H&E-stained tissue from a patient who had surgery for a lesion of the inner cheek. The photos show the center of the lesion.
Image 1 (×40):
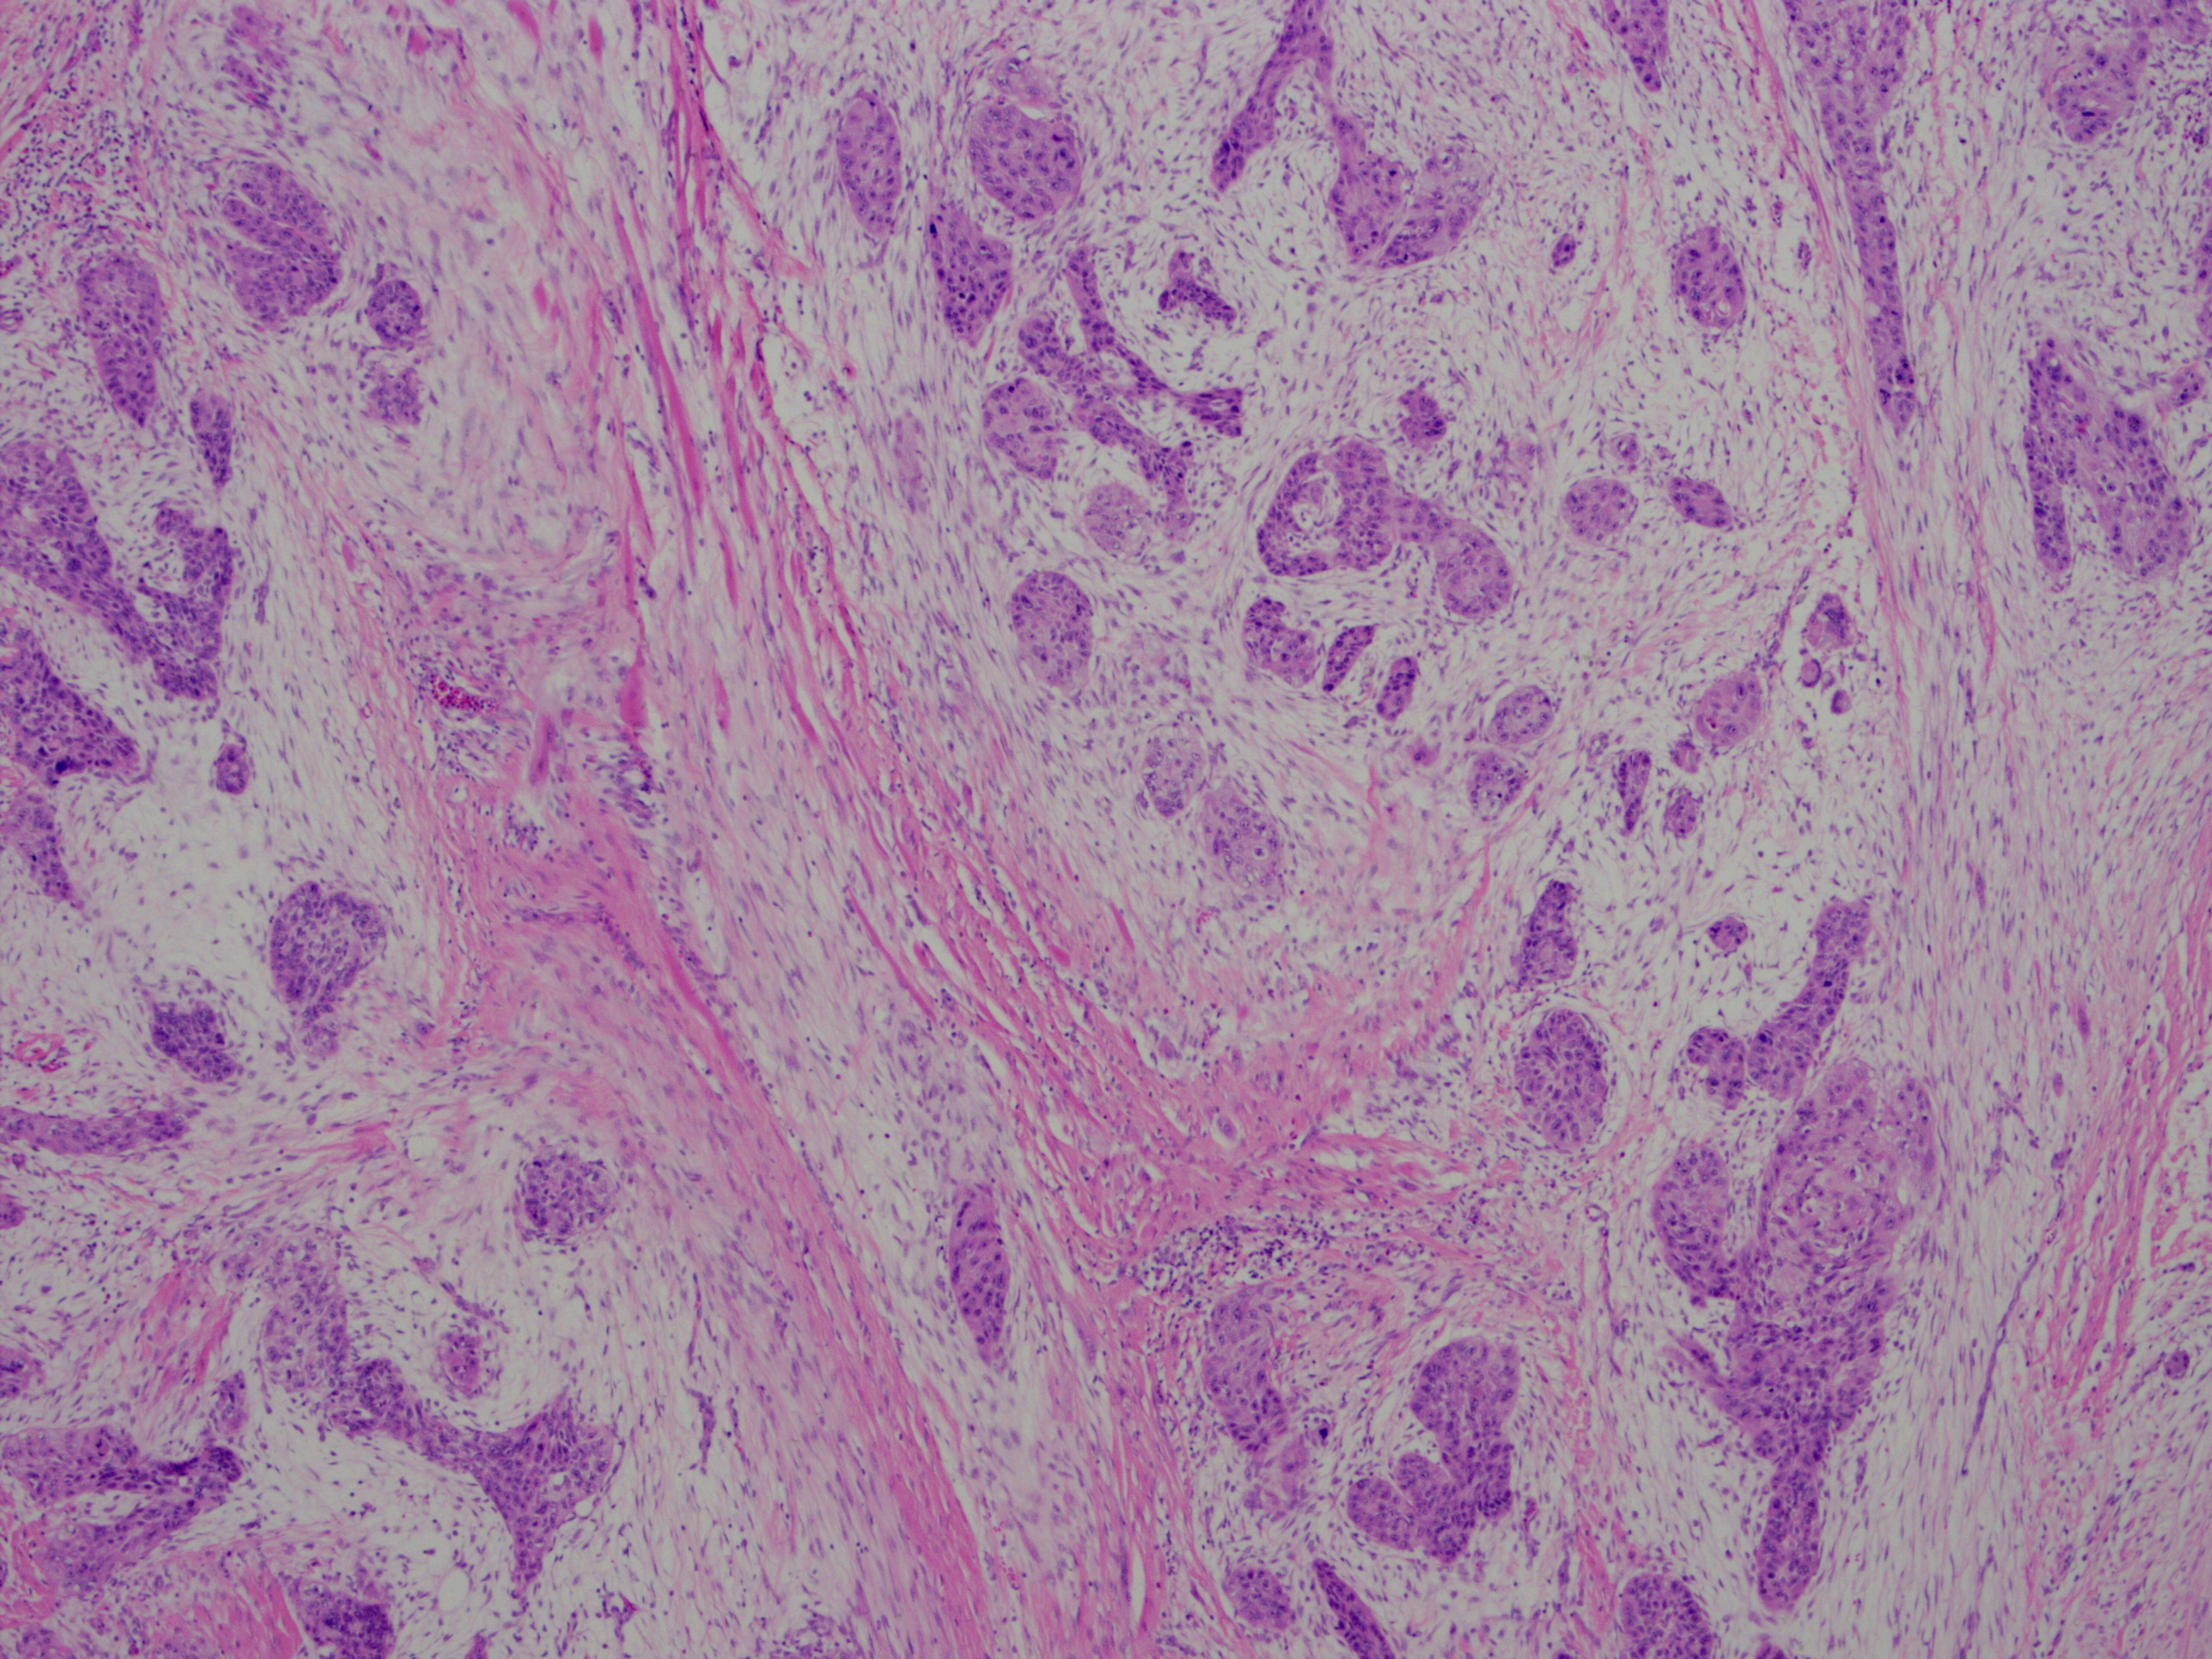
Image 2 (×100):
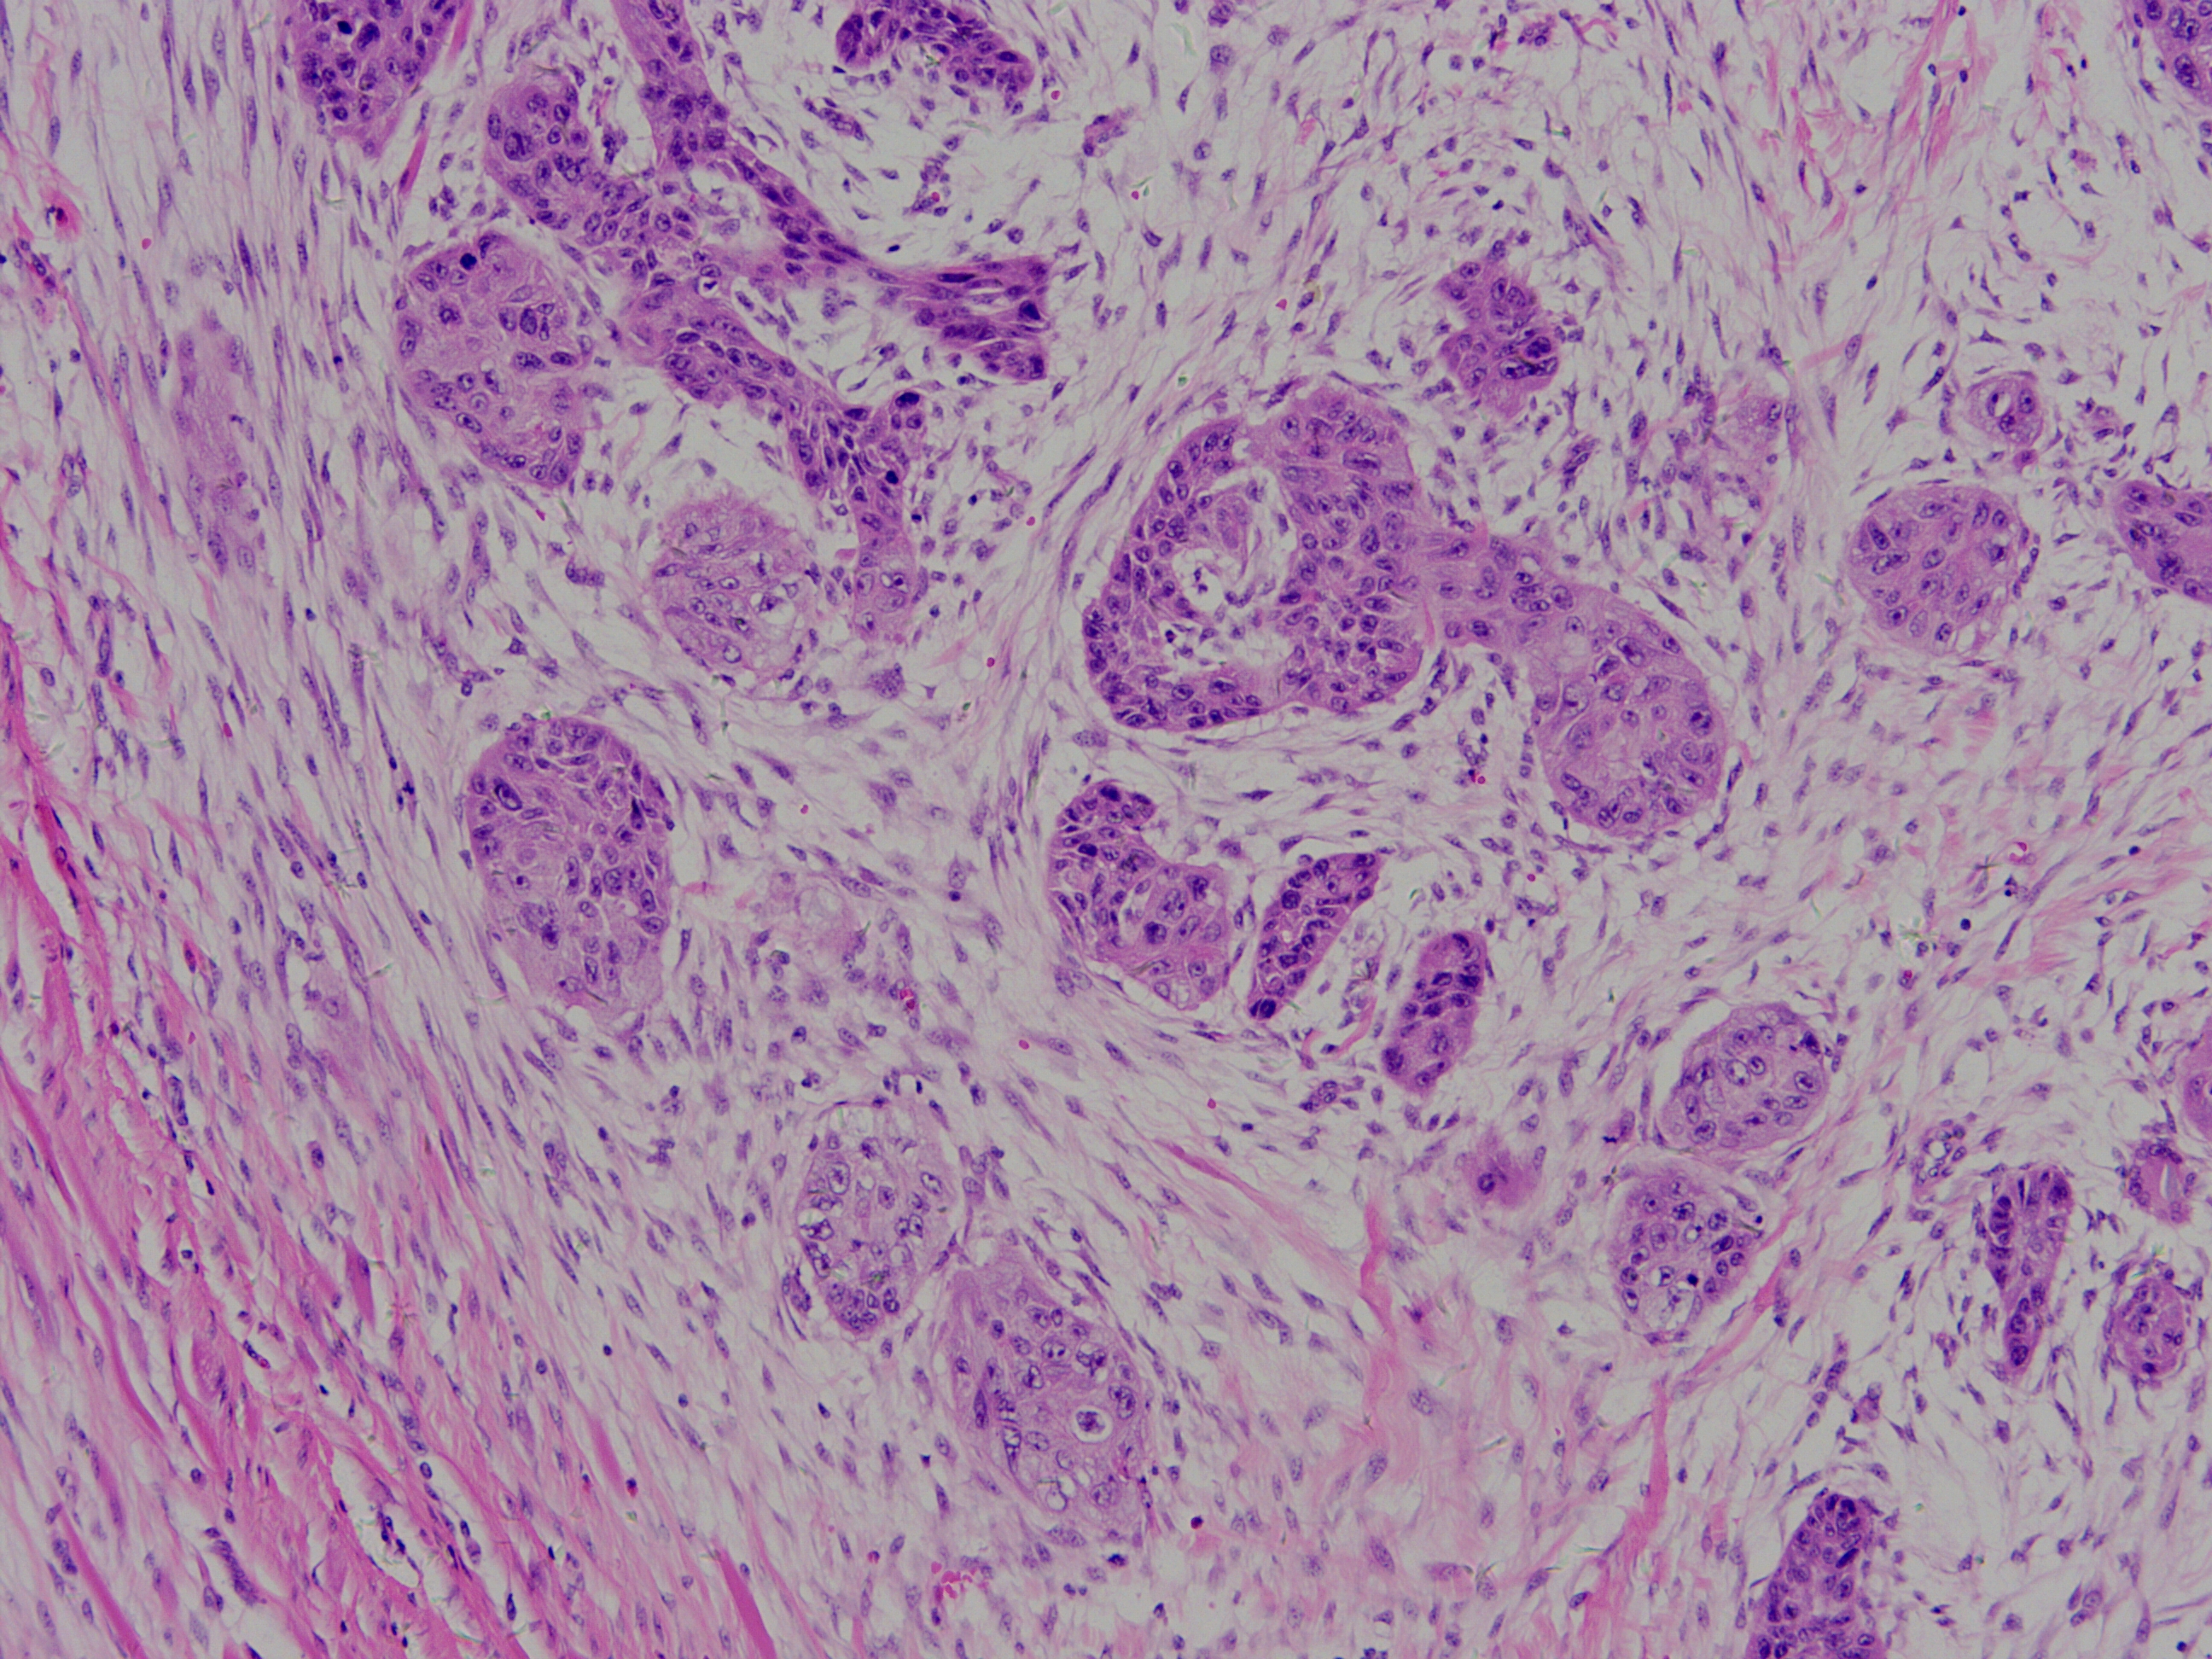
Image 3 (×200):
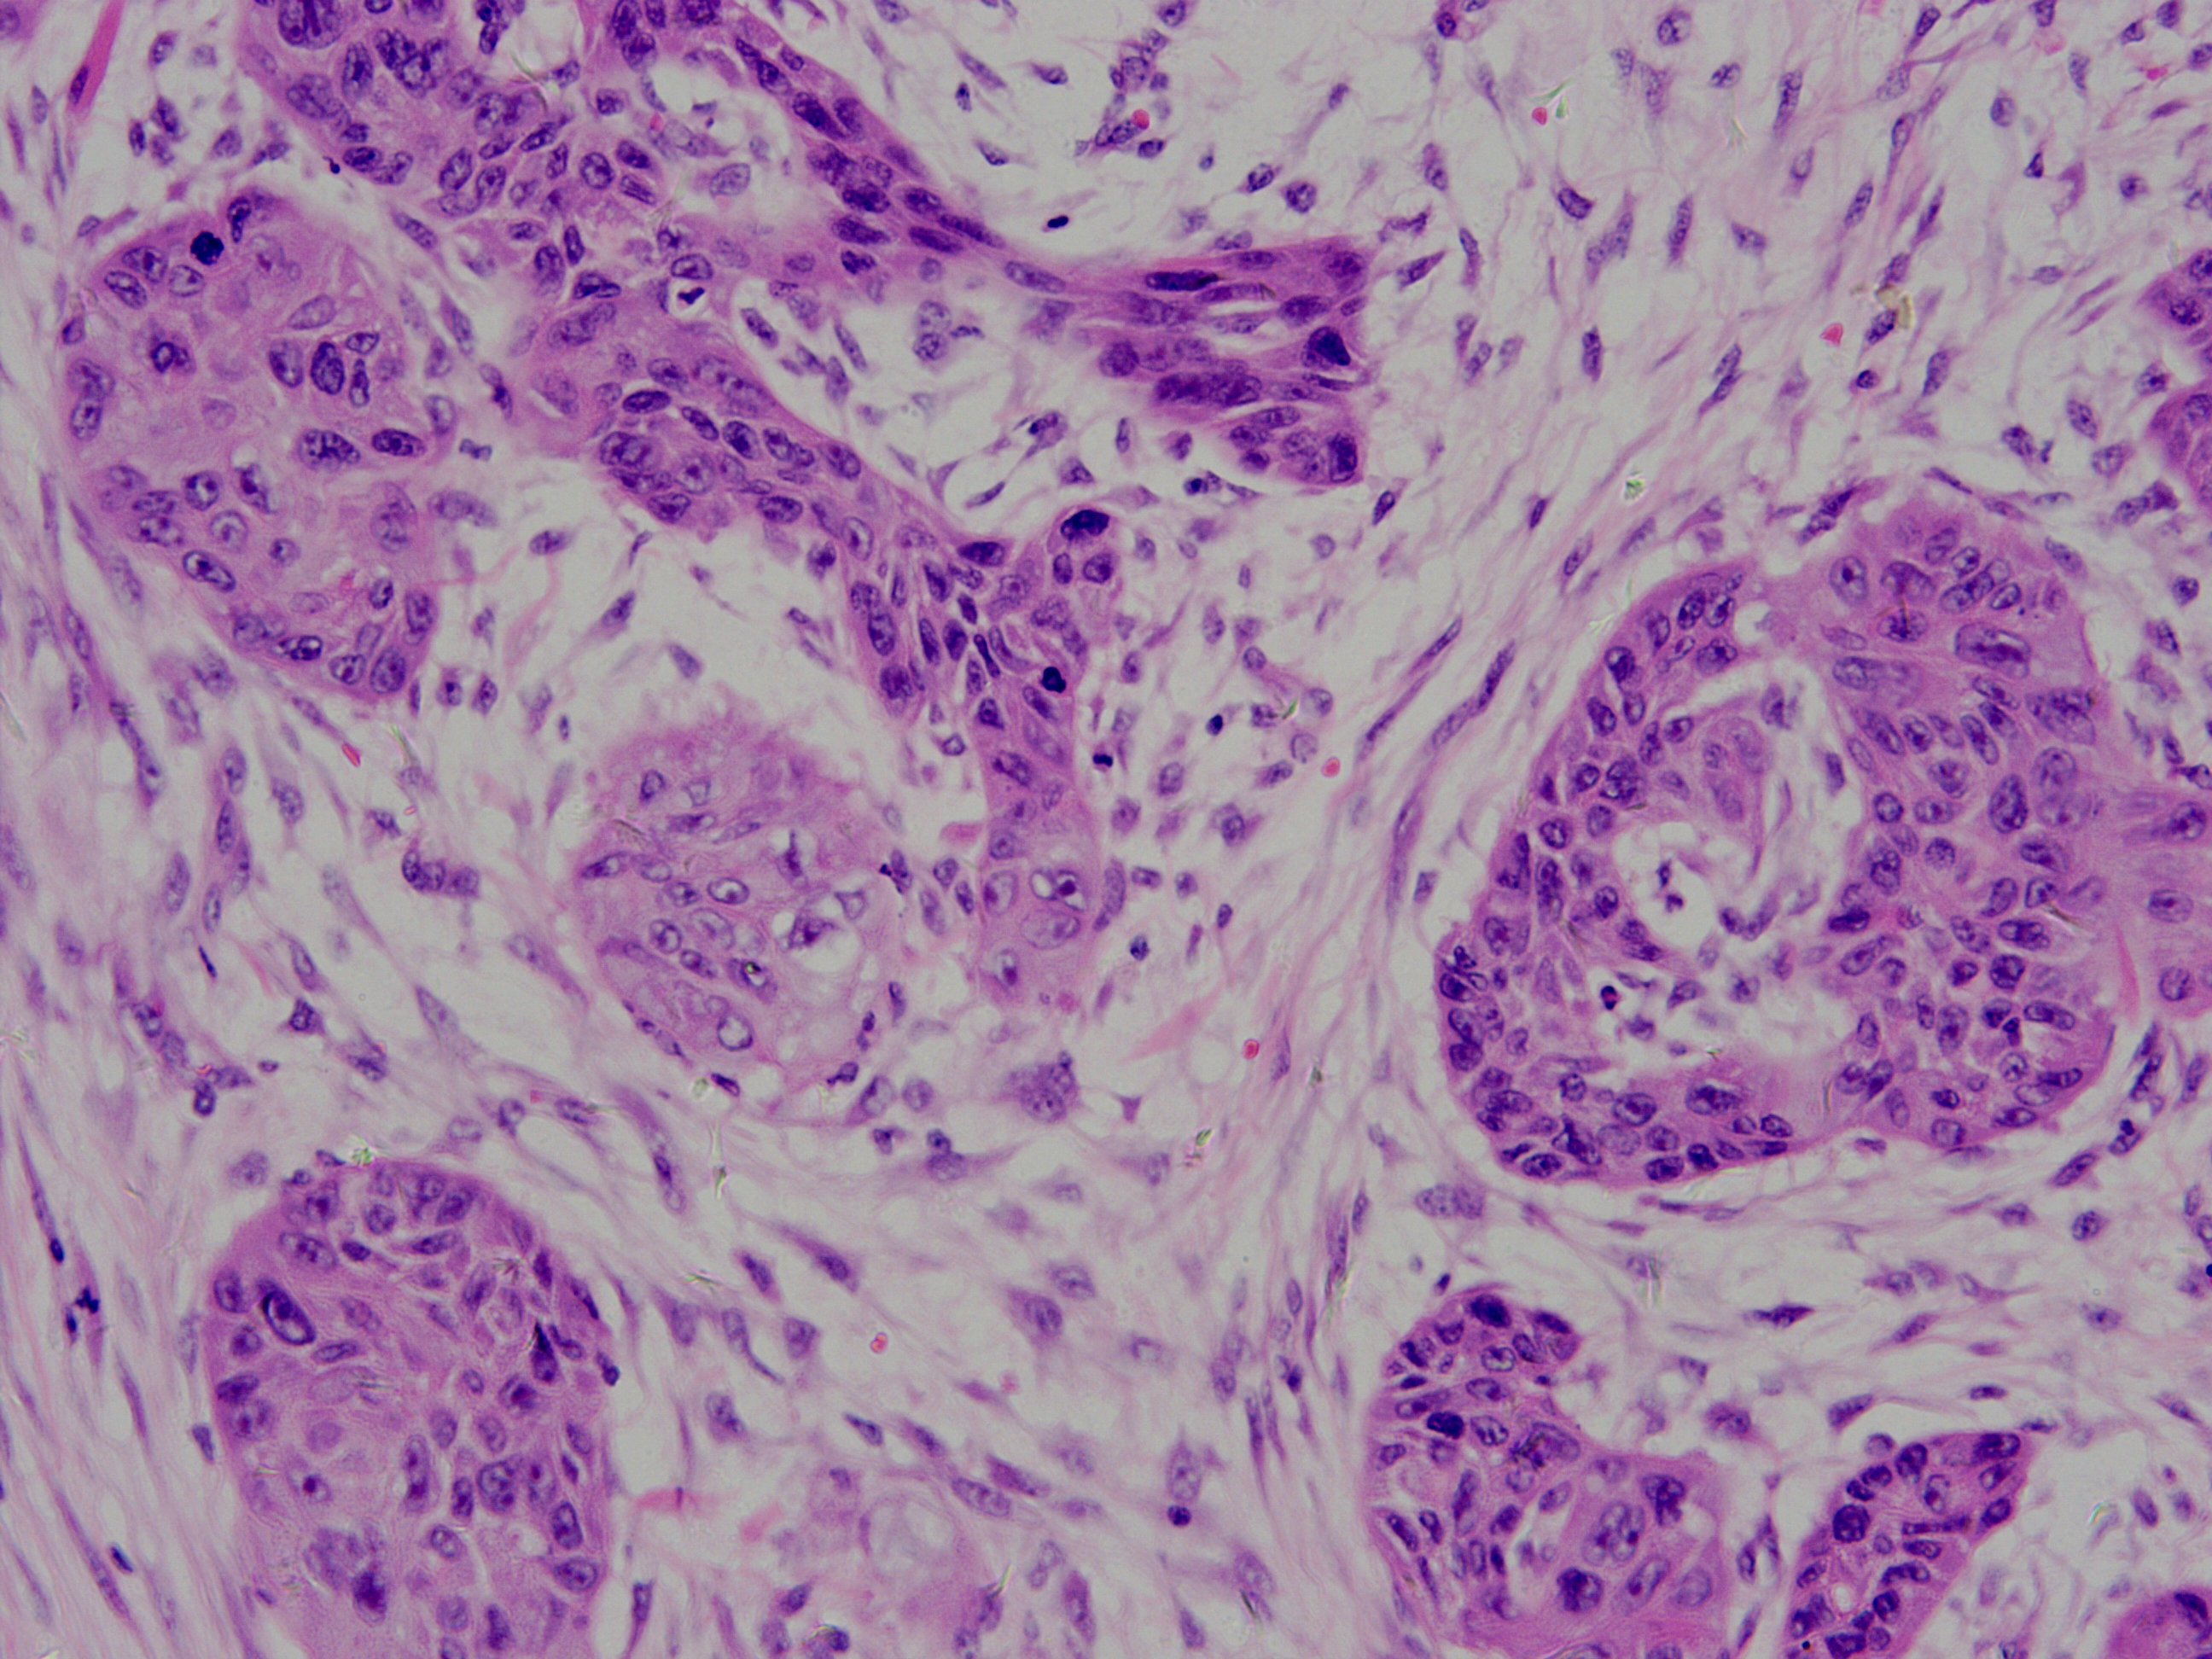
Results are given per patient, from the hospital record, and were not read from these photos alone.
{
  "diagnosis": "oral squamous cell carcinoma",
  "differentiation": "moderately differentiated",
  "recorded_in_chart": {
    "perineural_invasion": true,
    "vascular_invasion": false,
    "lymph_node_metastasis": false,
    "resection_margin": "positive"
  }
}